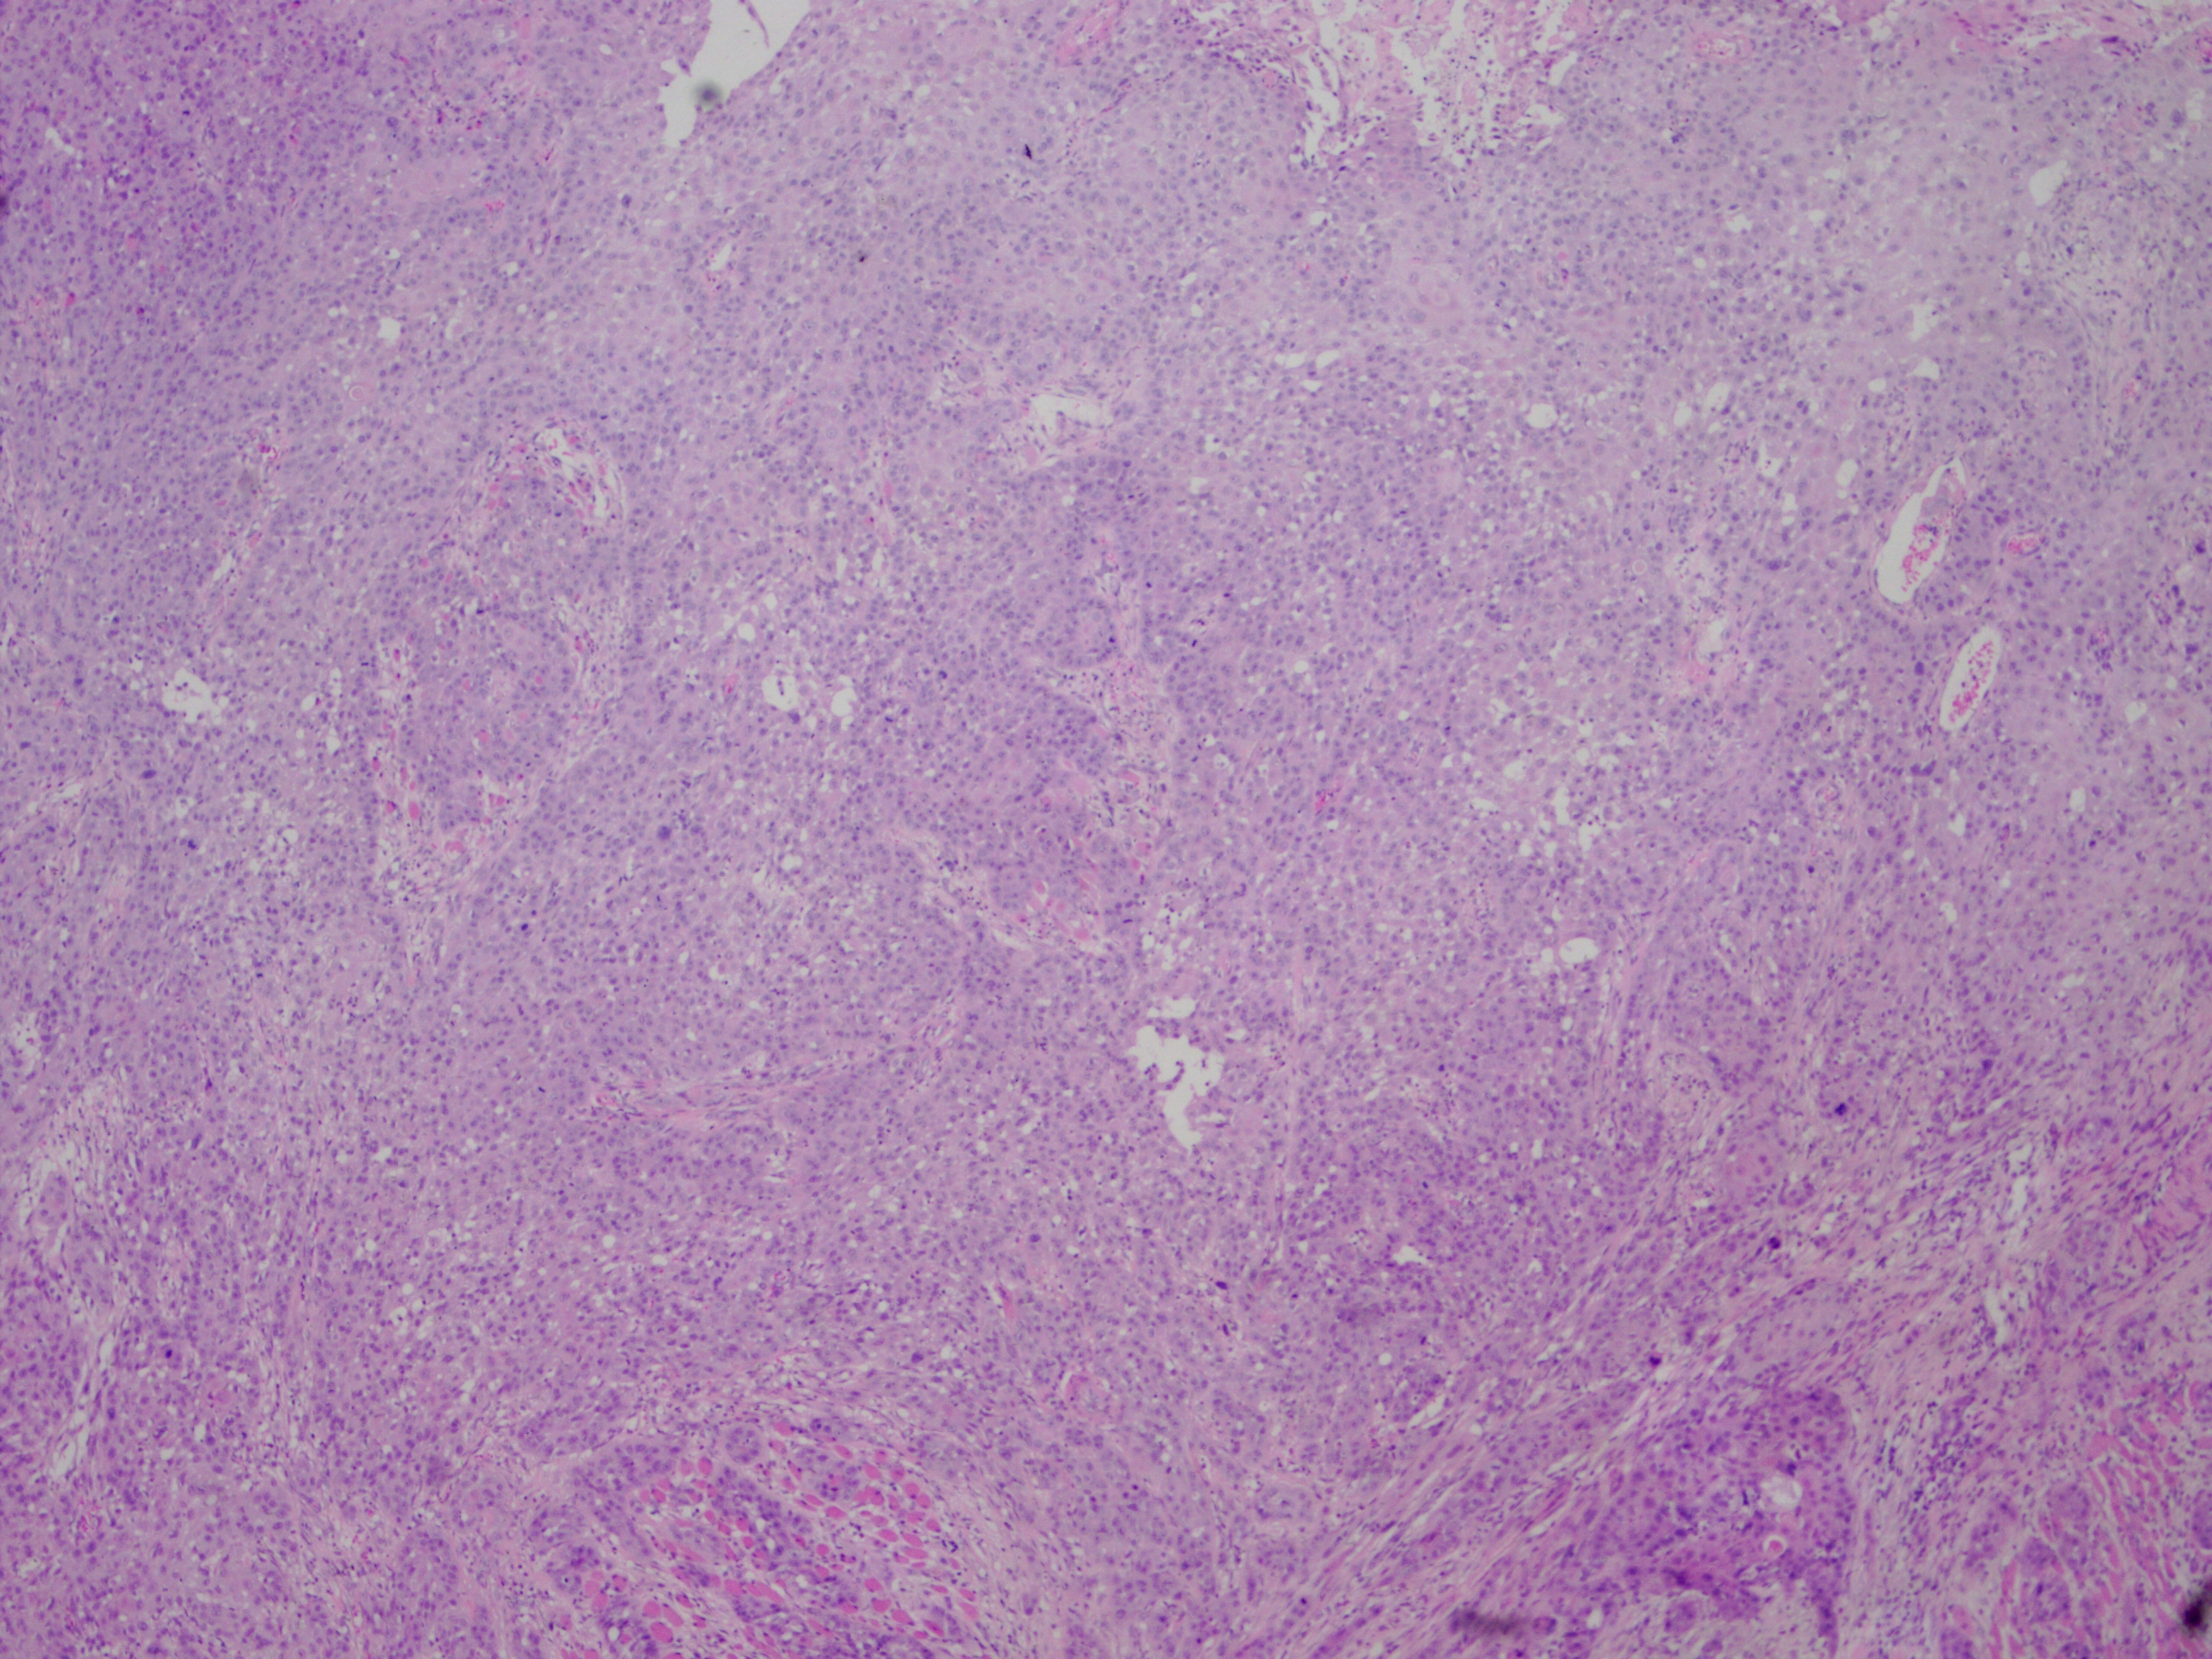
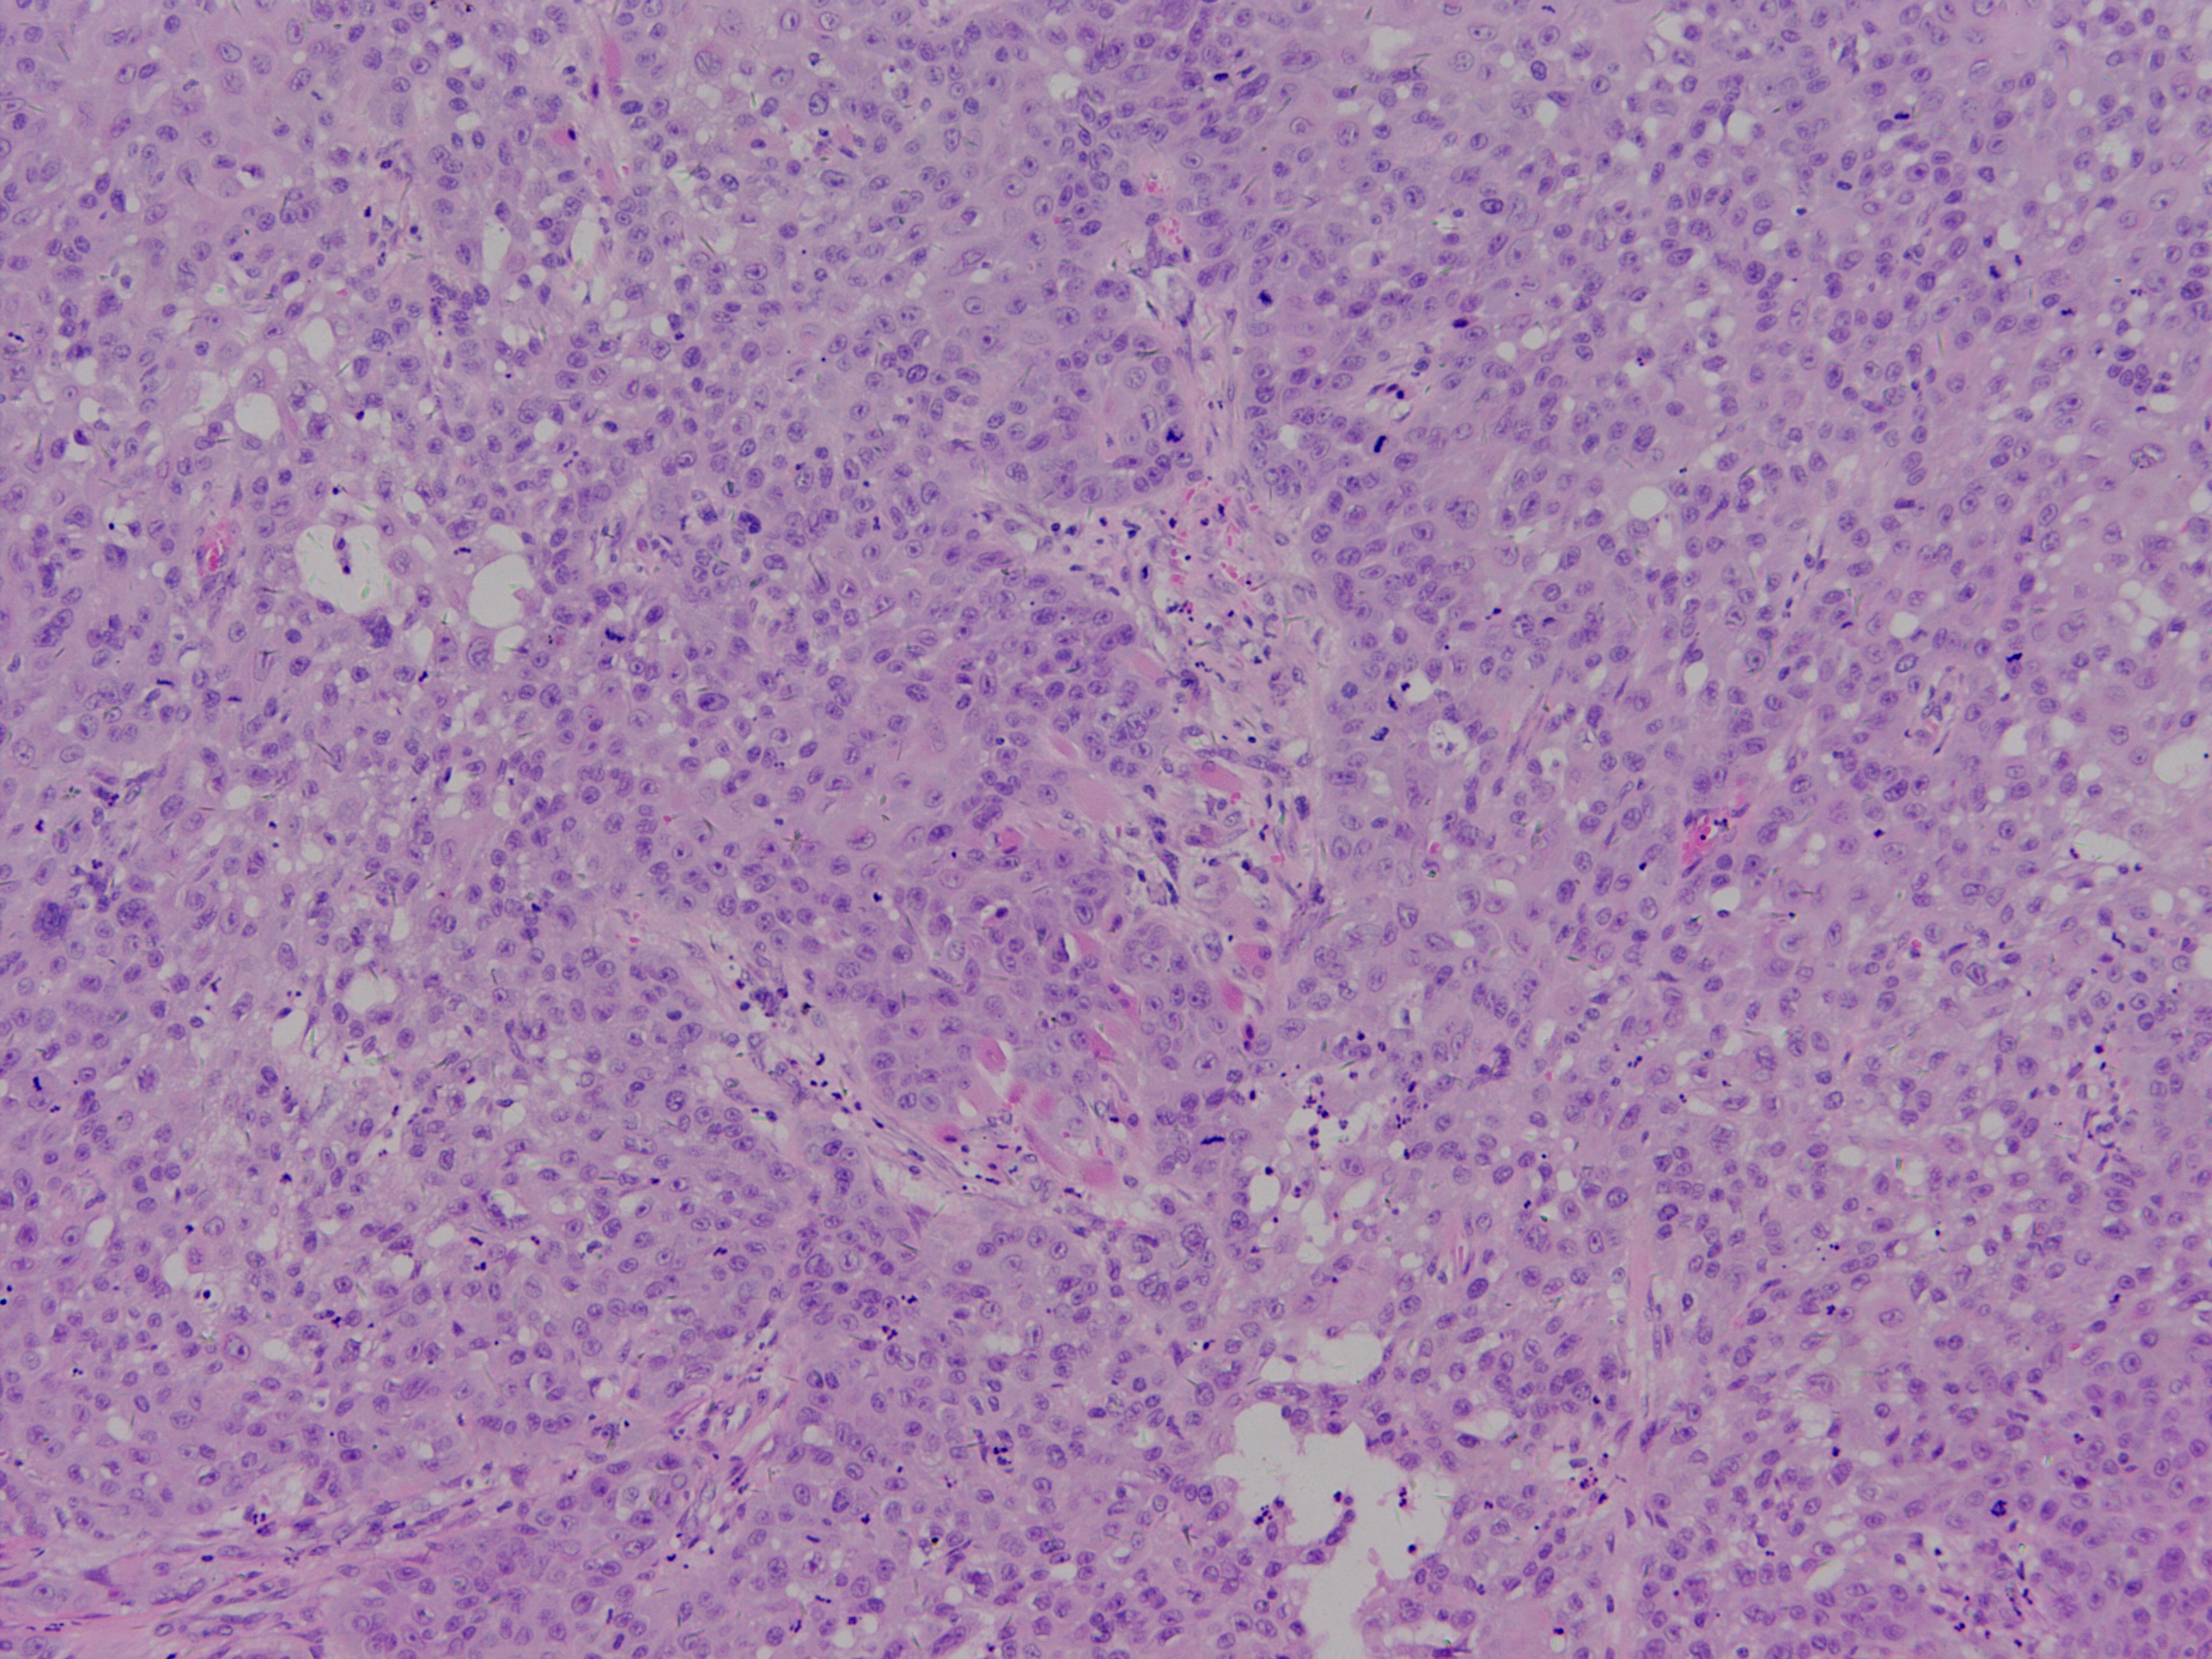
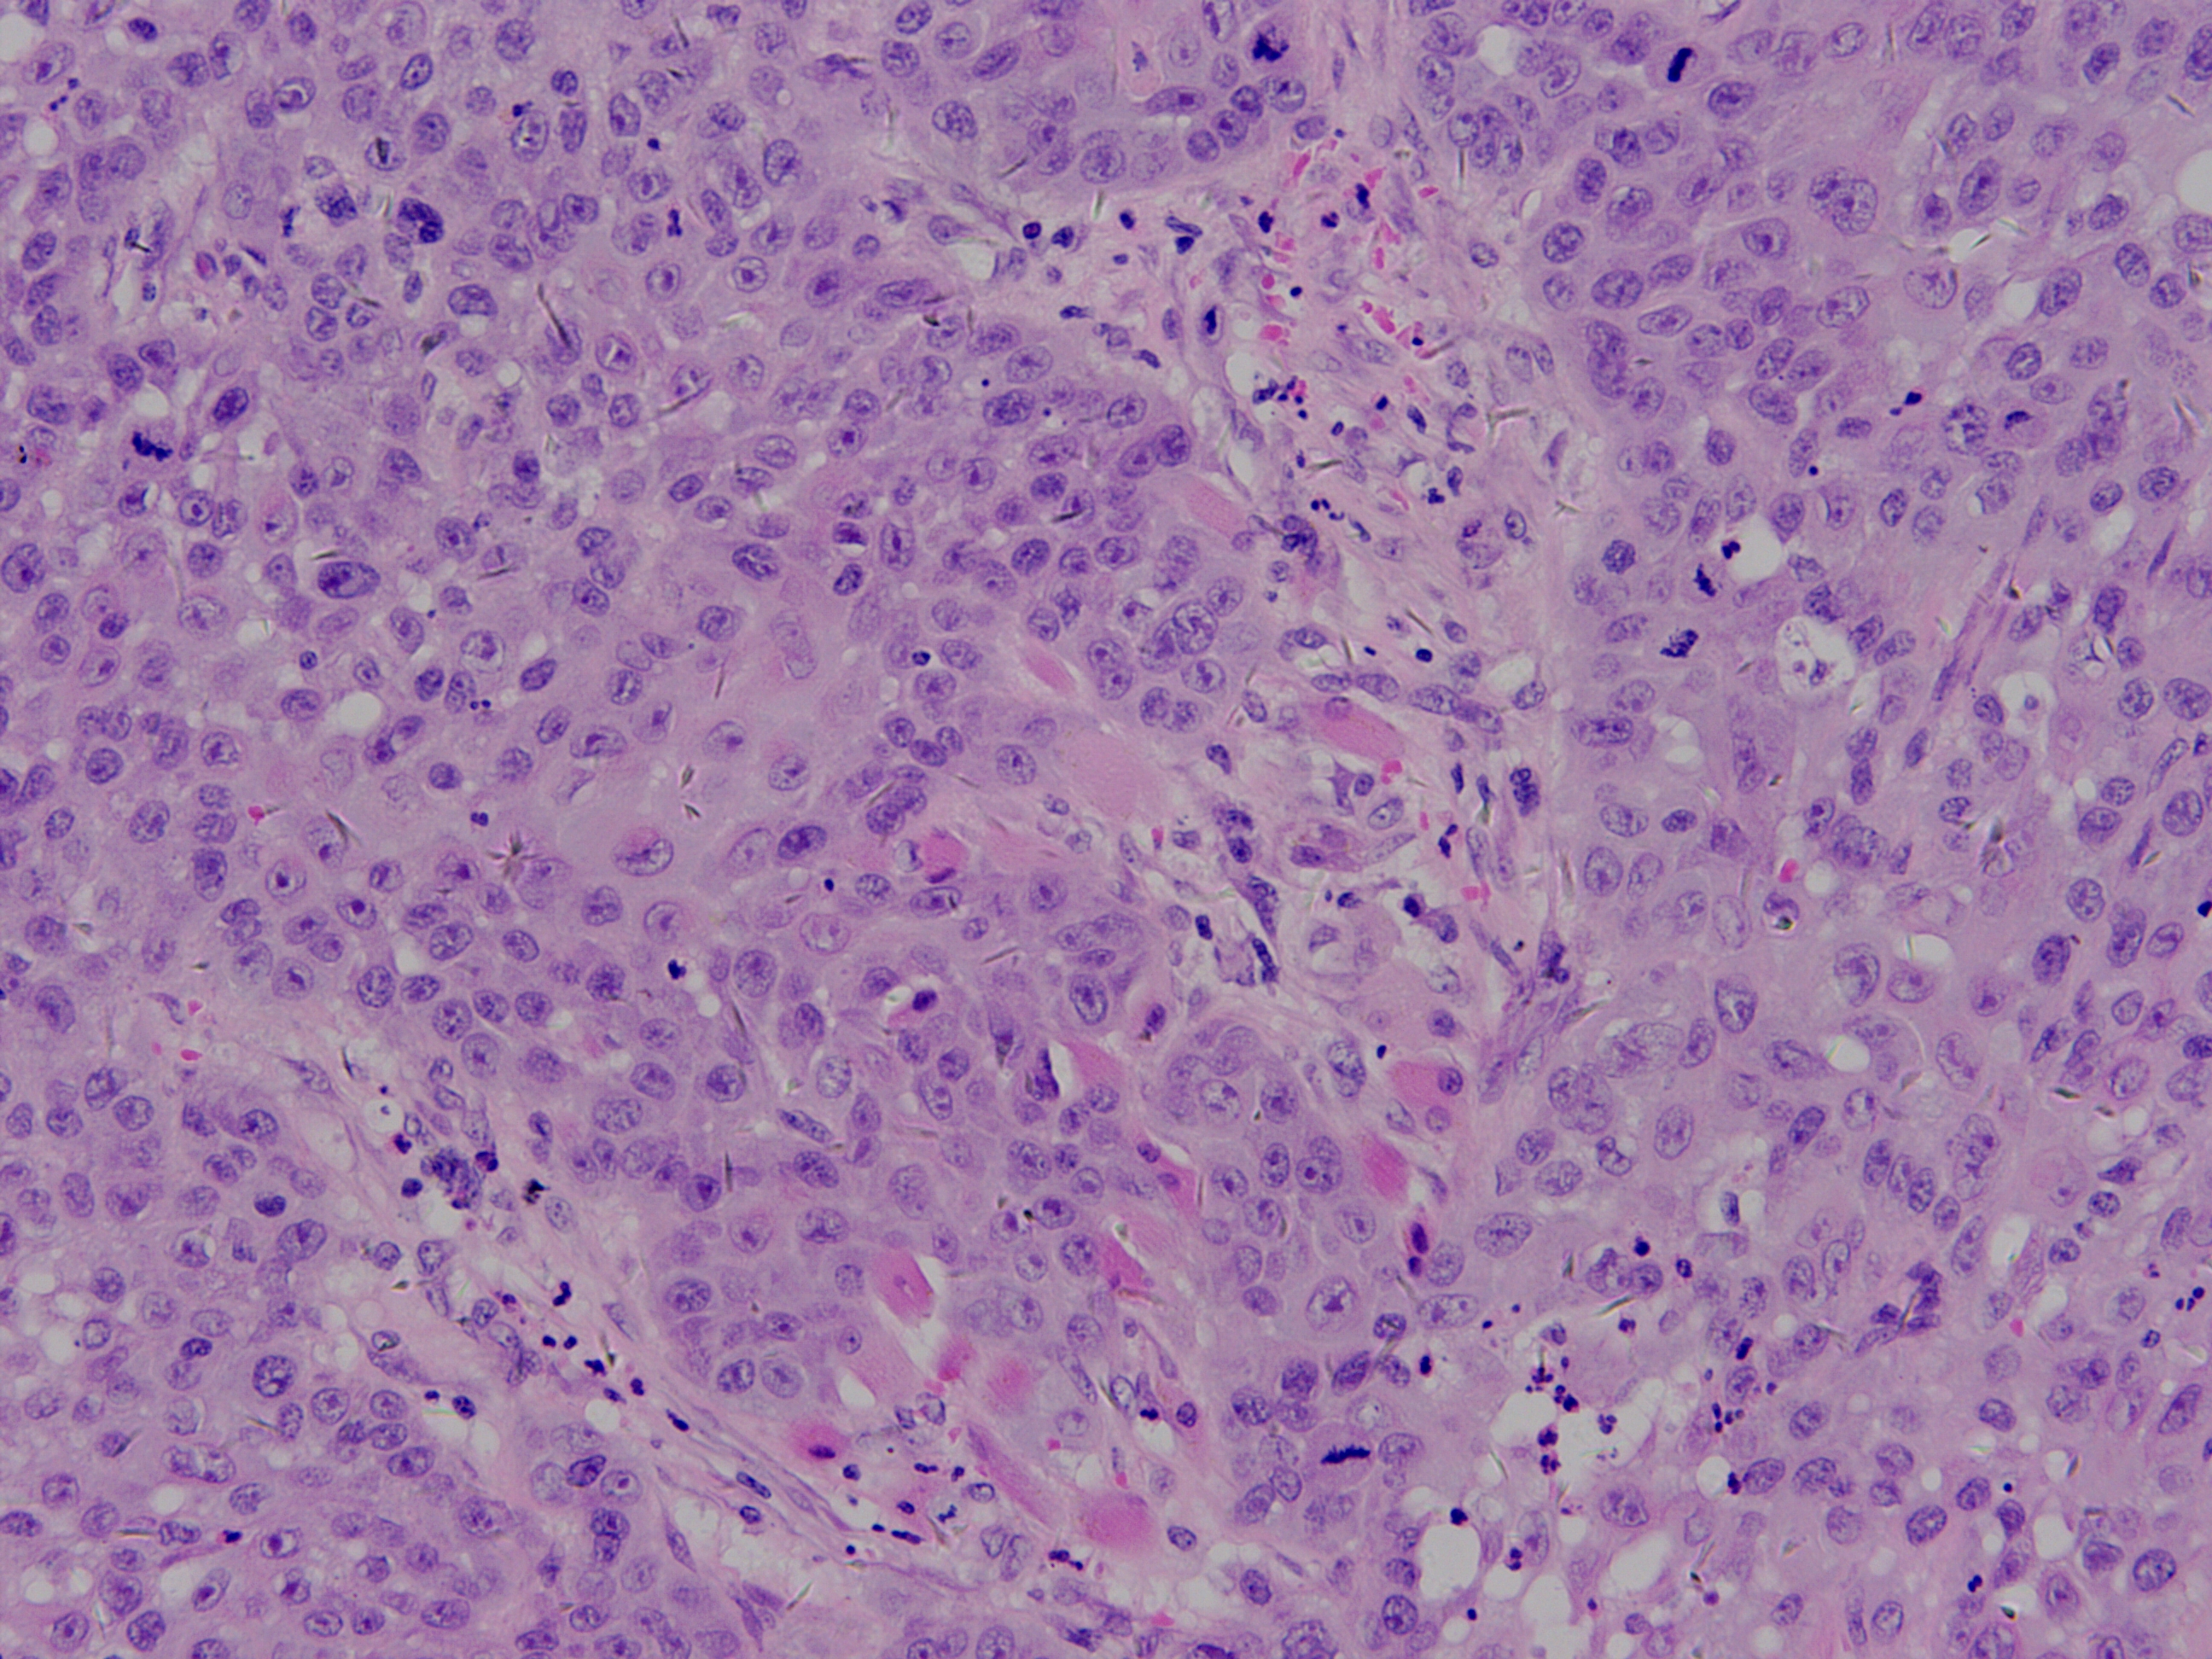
Formalin-fixed, paraffin-embedded tissue from the tongue, stained with H&E; three microscope photos from the central part of the tumor using 4x, 10x and 20x objectives, in that order.
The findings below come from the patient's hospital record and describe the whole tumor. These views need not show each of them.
The tumor was diagnosed as squamous cell carcinoma (SCC), moderately differentiated. The record shows no vascular invasion, perineural invasion or regional lymph node metastasis. The surgical margin was recorded as negative.